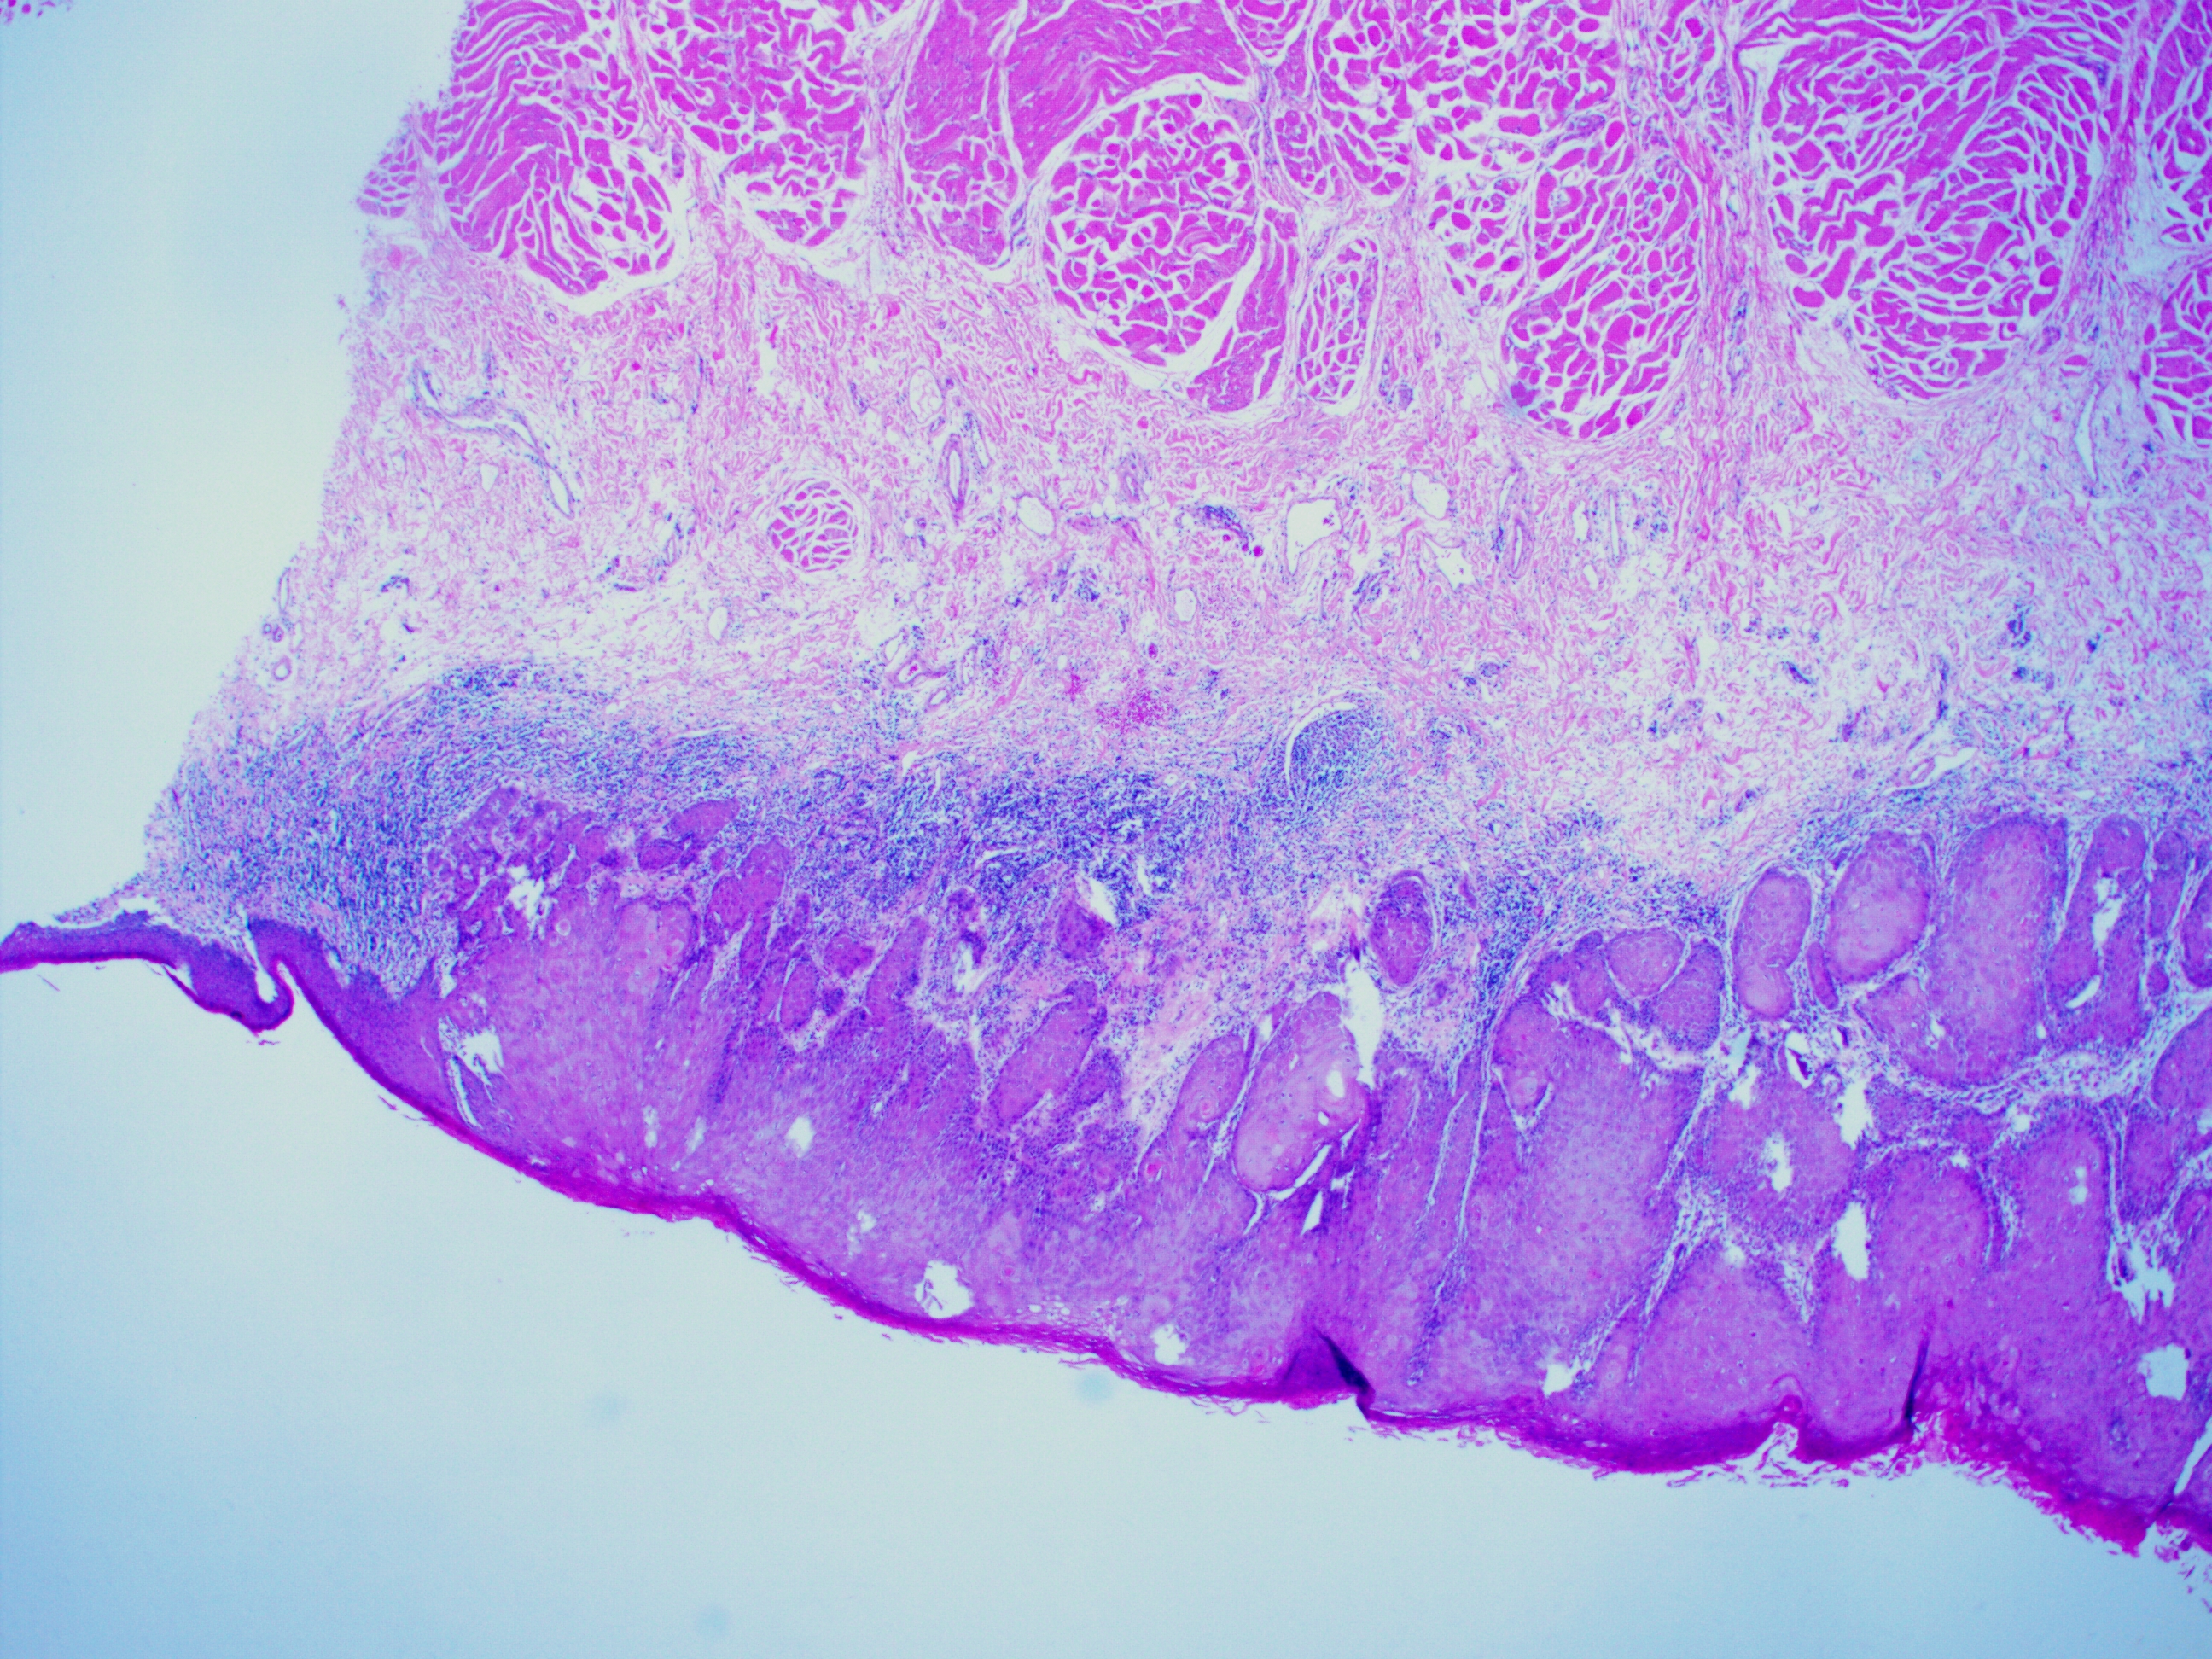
Above: original magnification ×20.
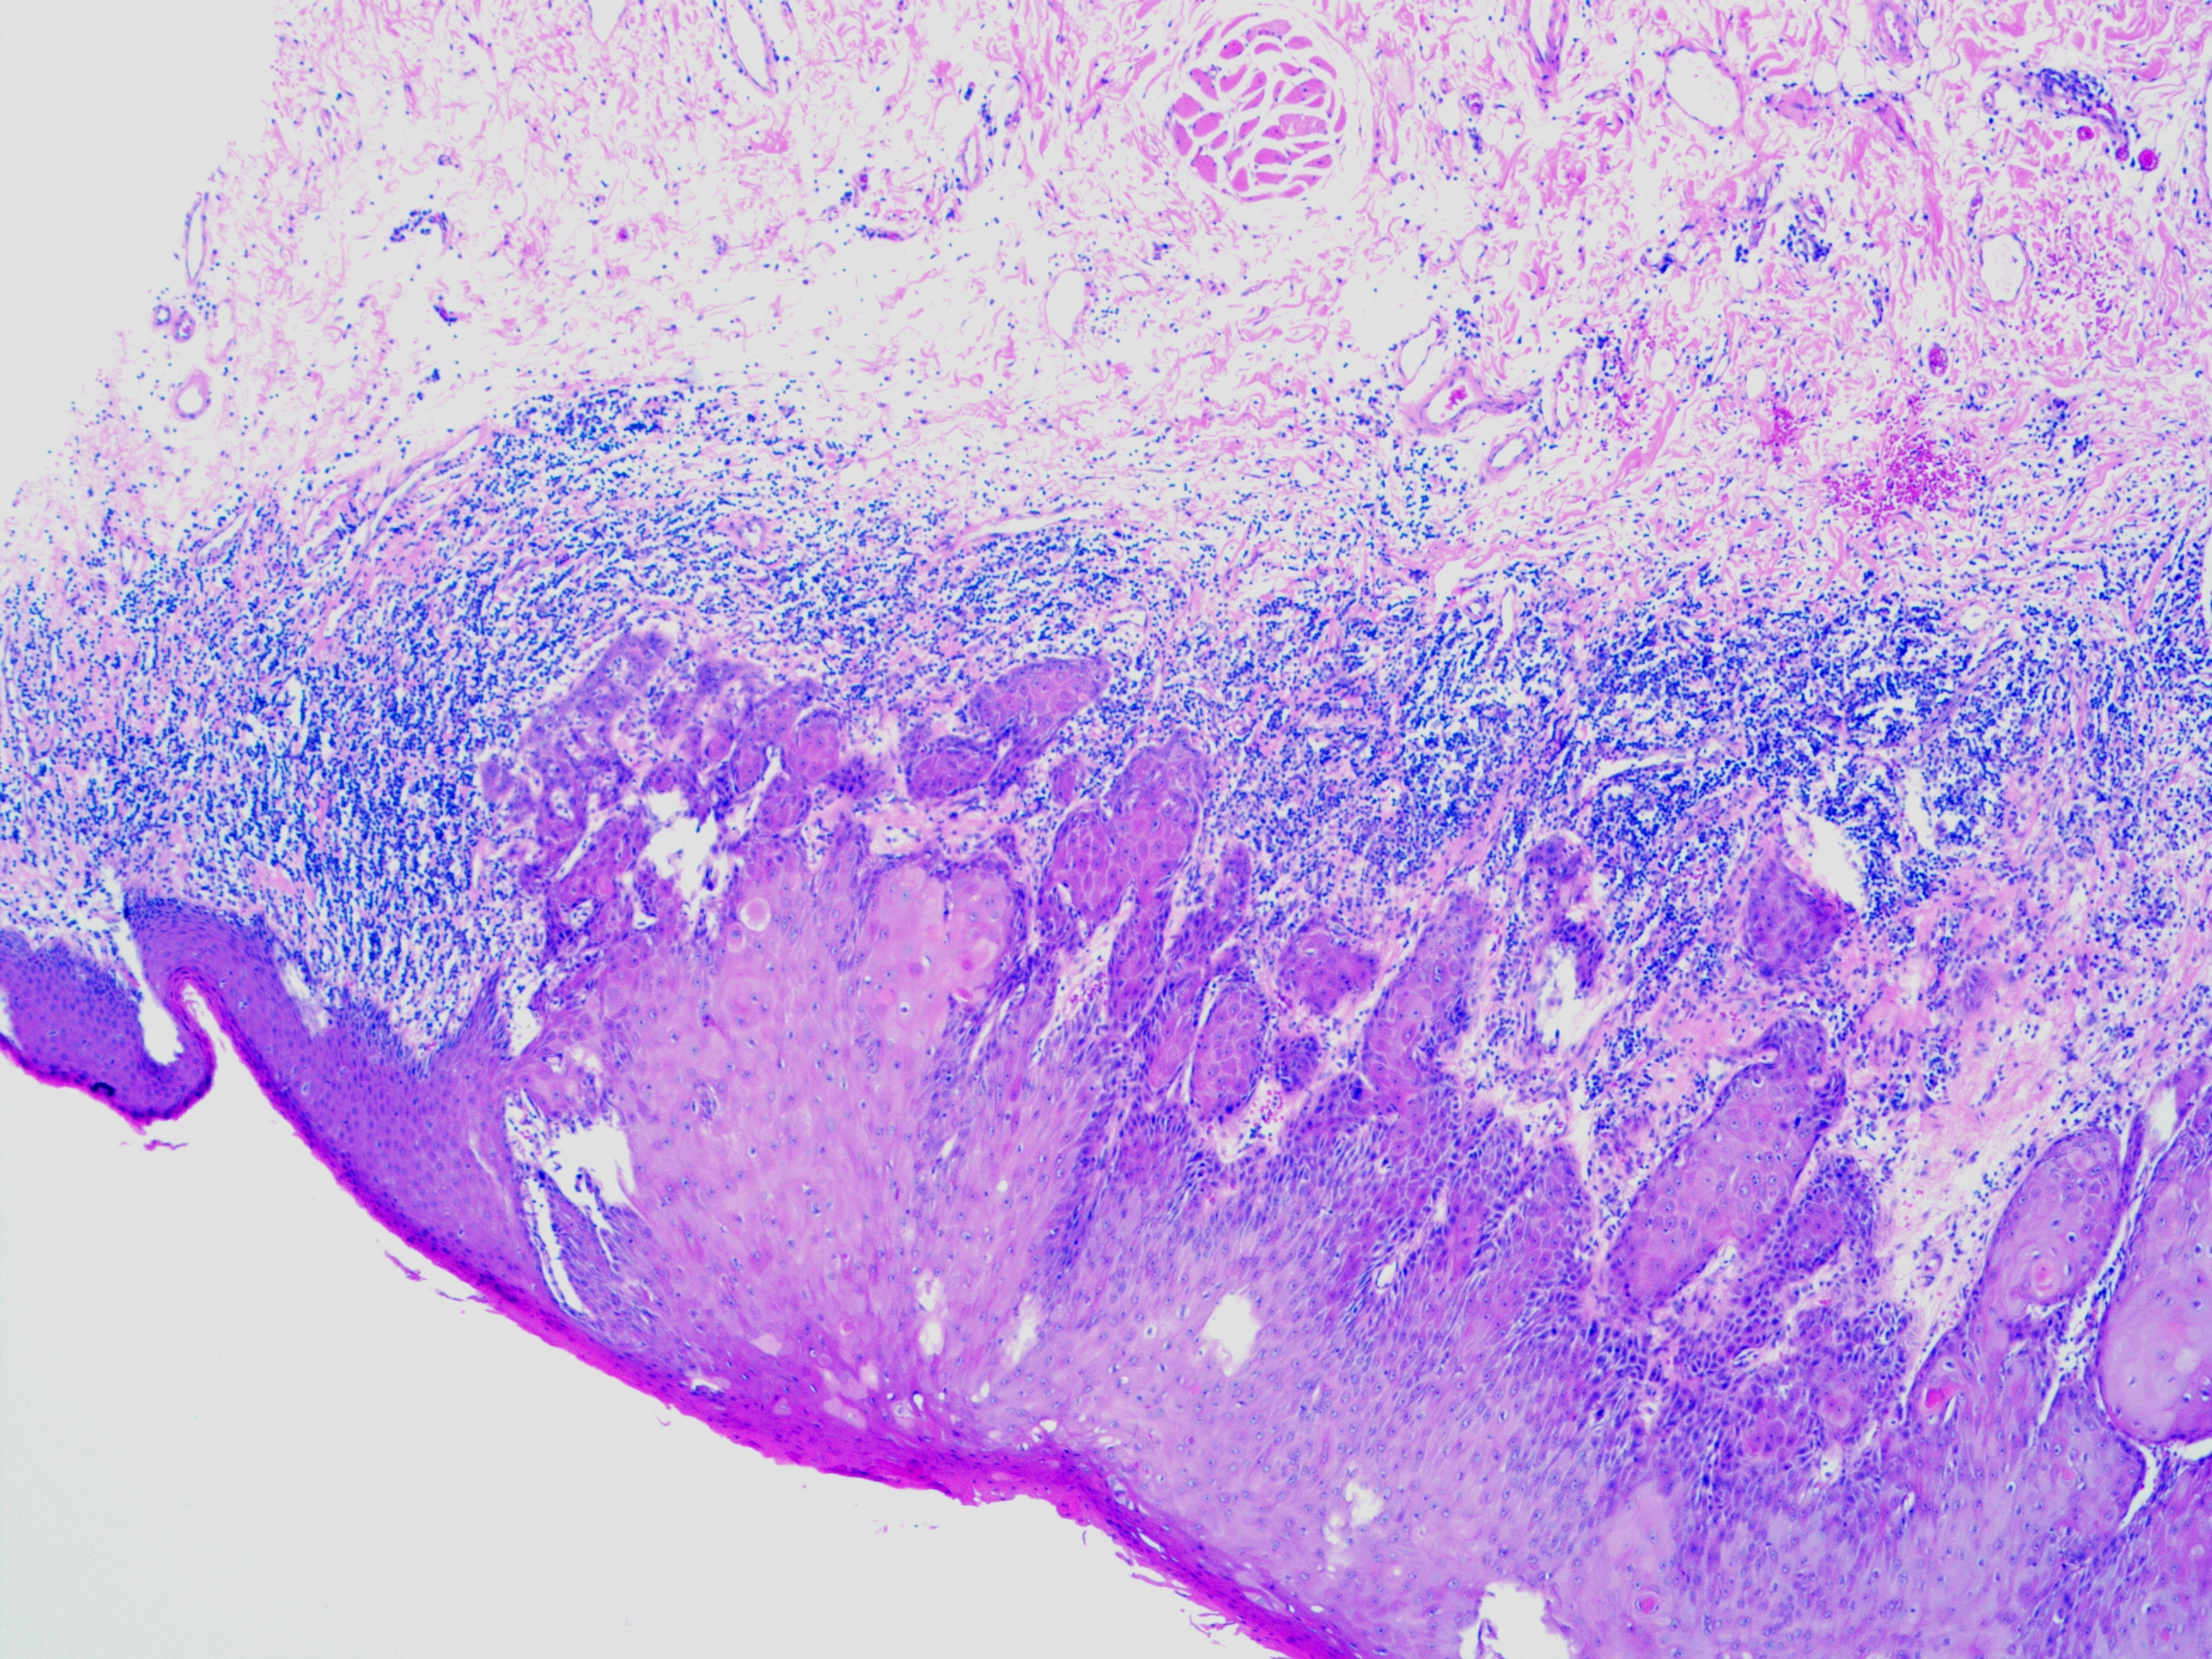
Above: original magnification ×40.
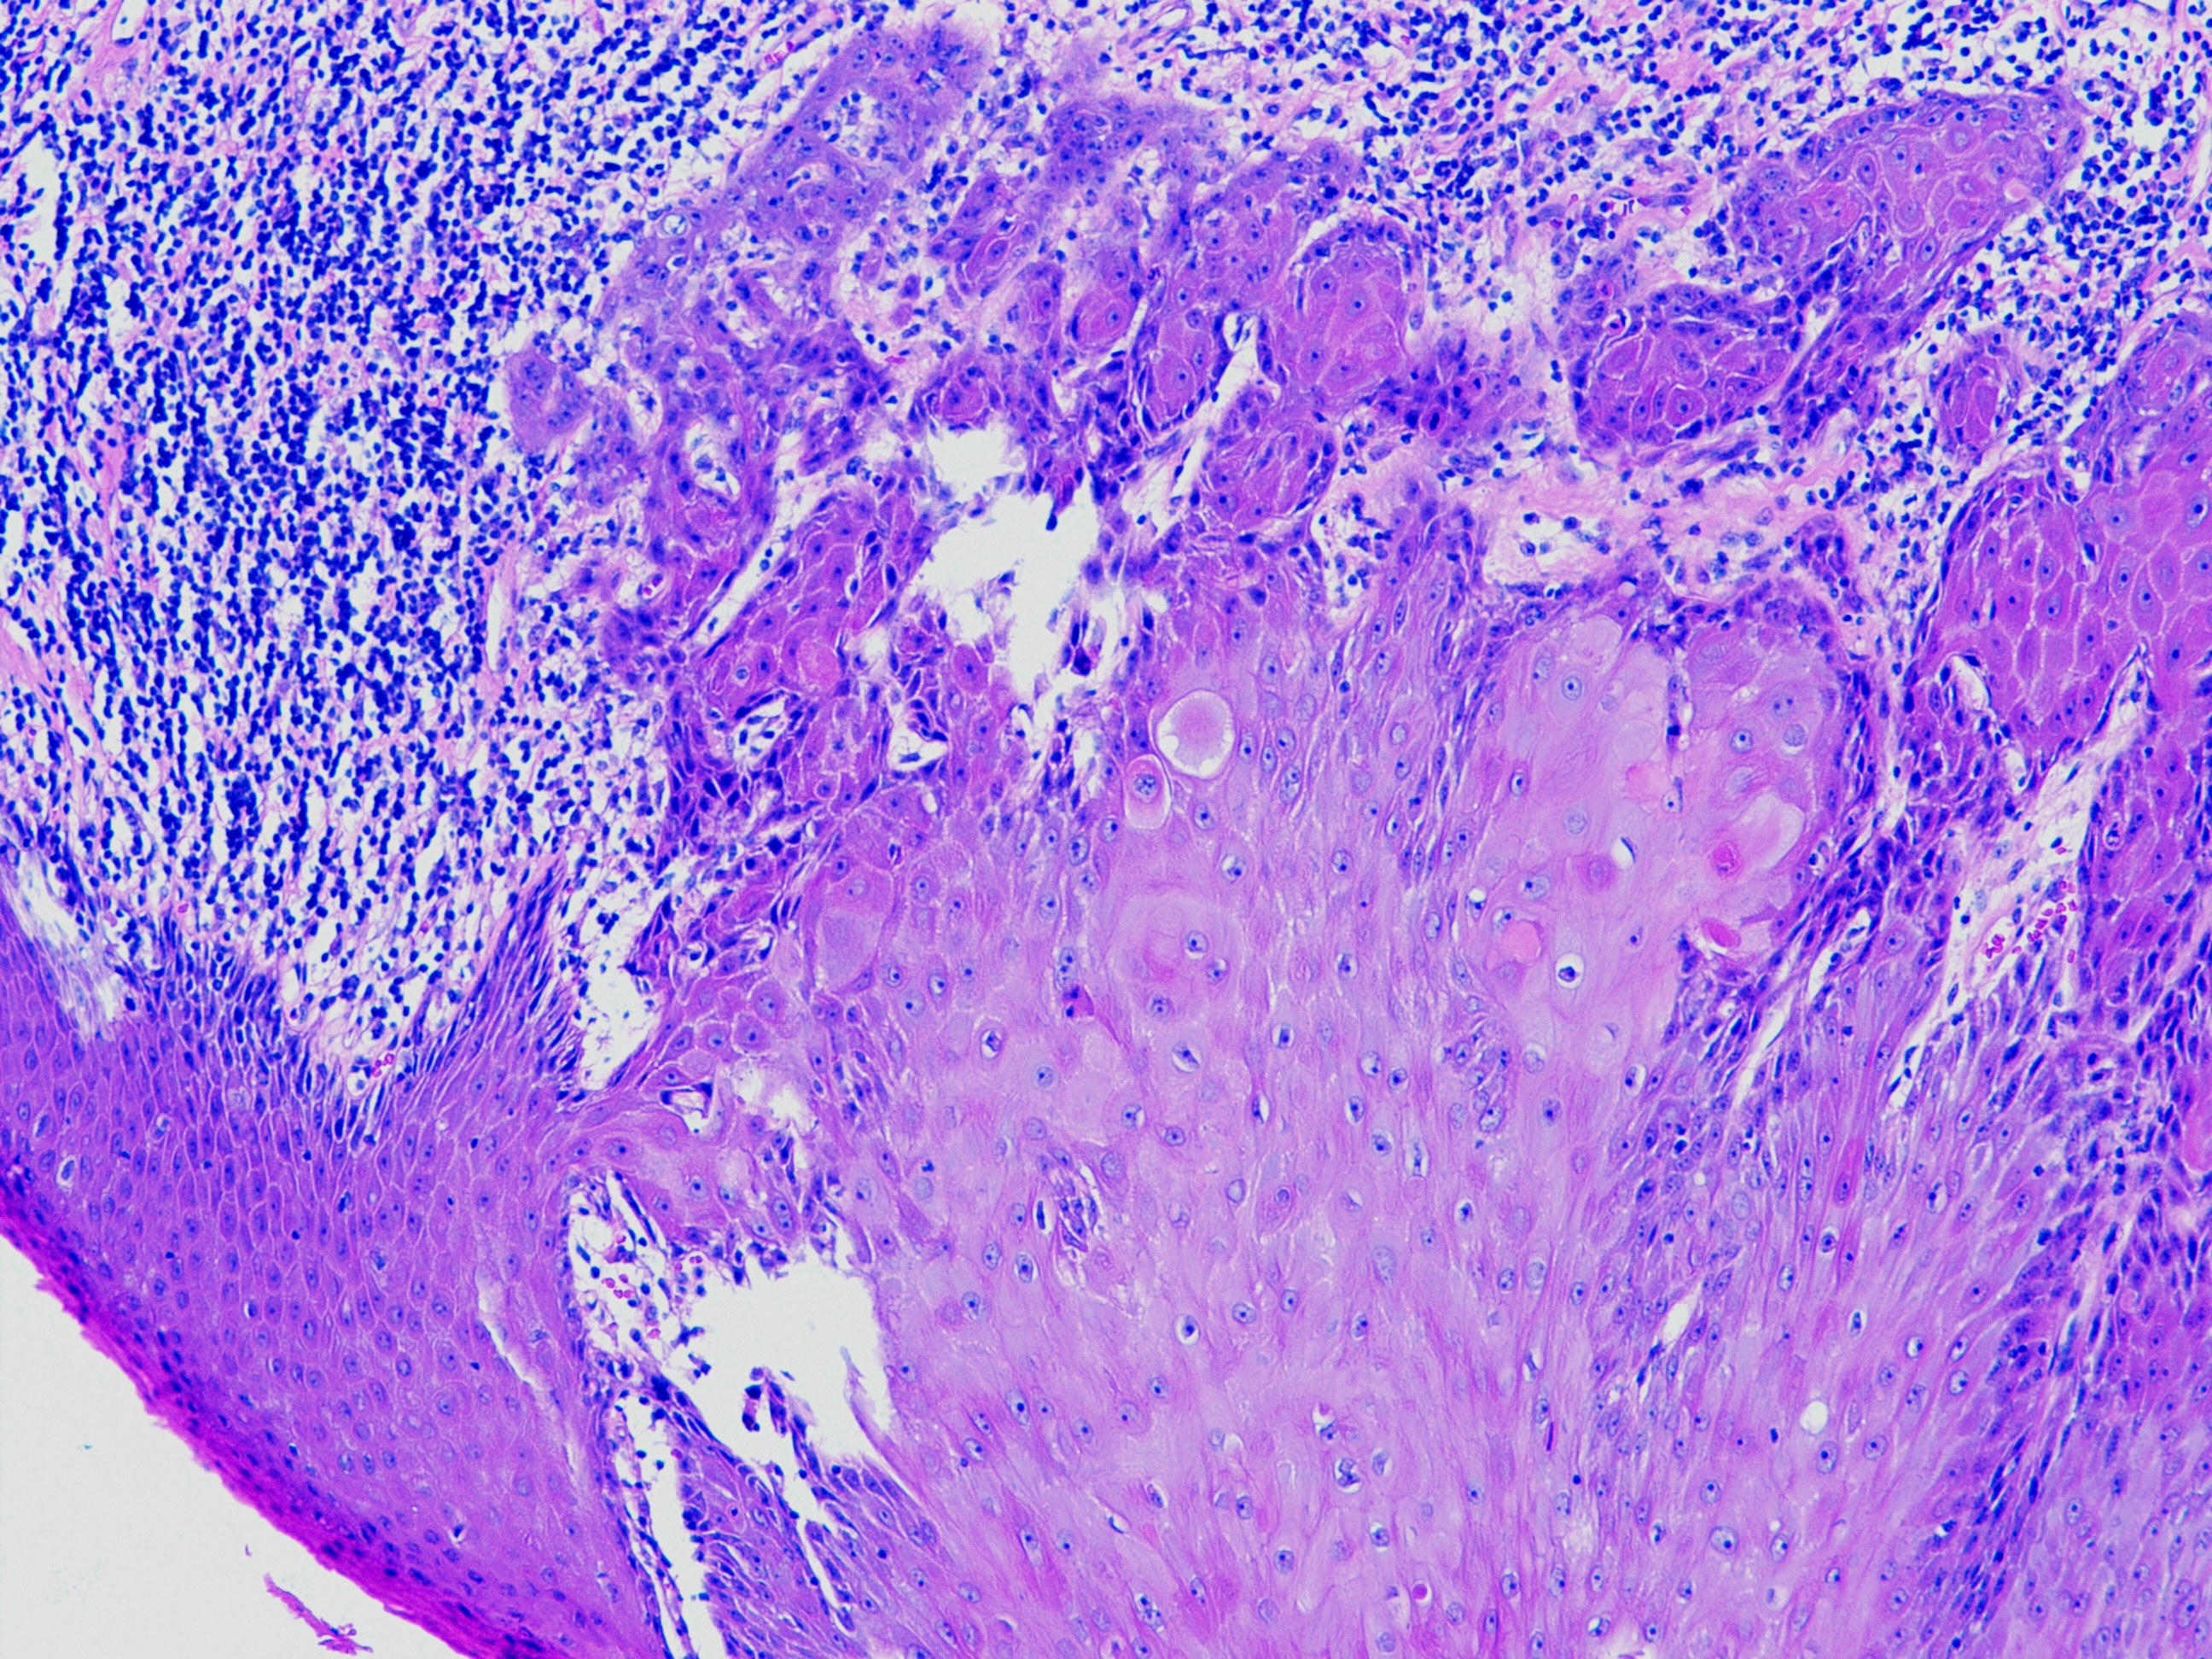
Above: original magnification ×100.
Histology of a lesion of the gingiva or jaw (H&E). The pathologist photographed the lesion.
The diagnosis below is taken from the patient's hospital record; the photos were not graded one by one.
{"diagnosis": "squamous cell carcinoma", "differentiation": "well differentiated"}